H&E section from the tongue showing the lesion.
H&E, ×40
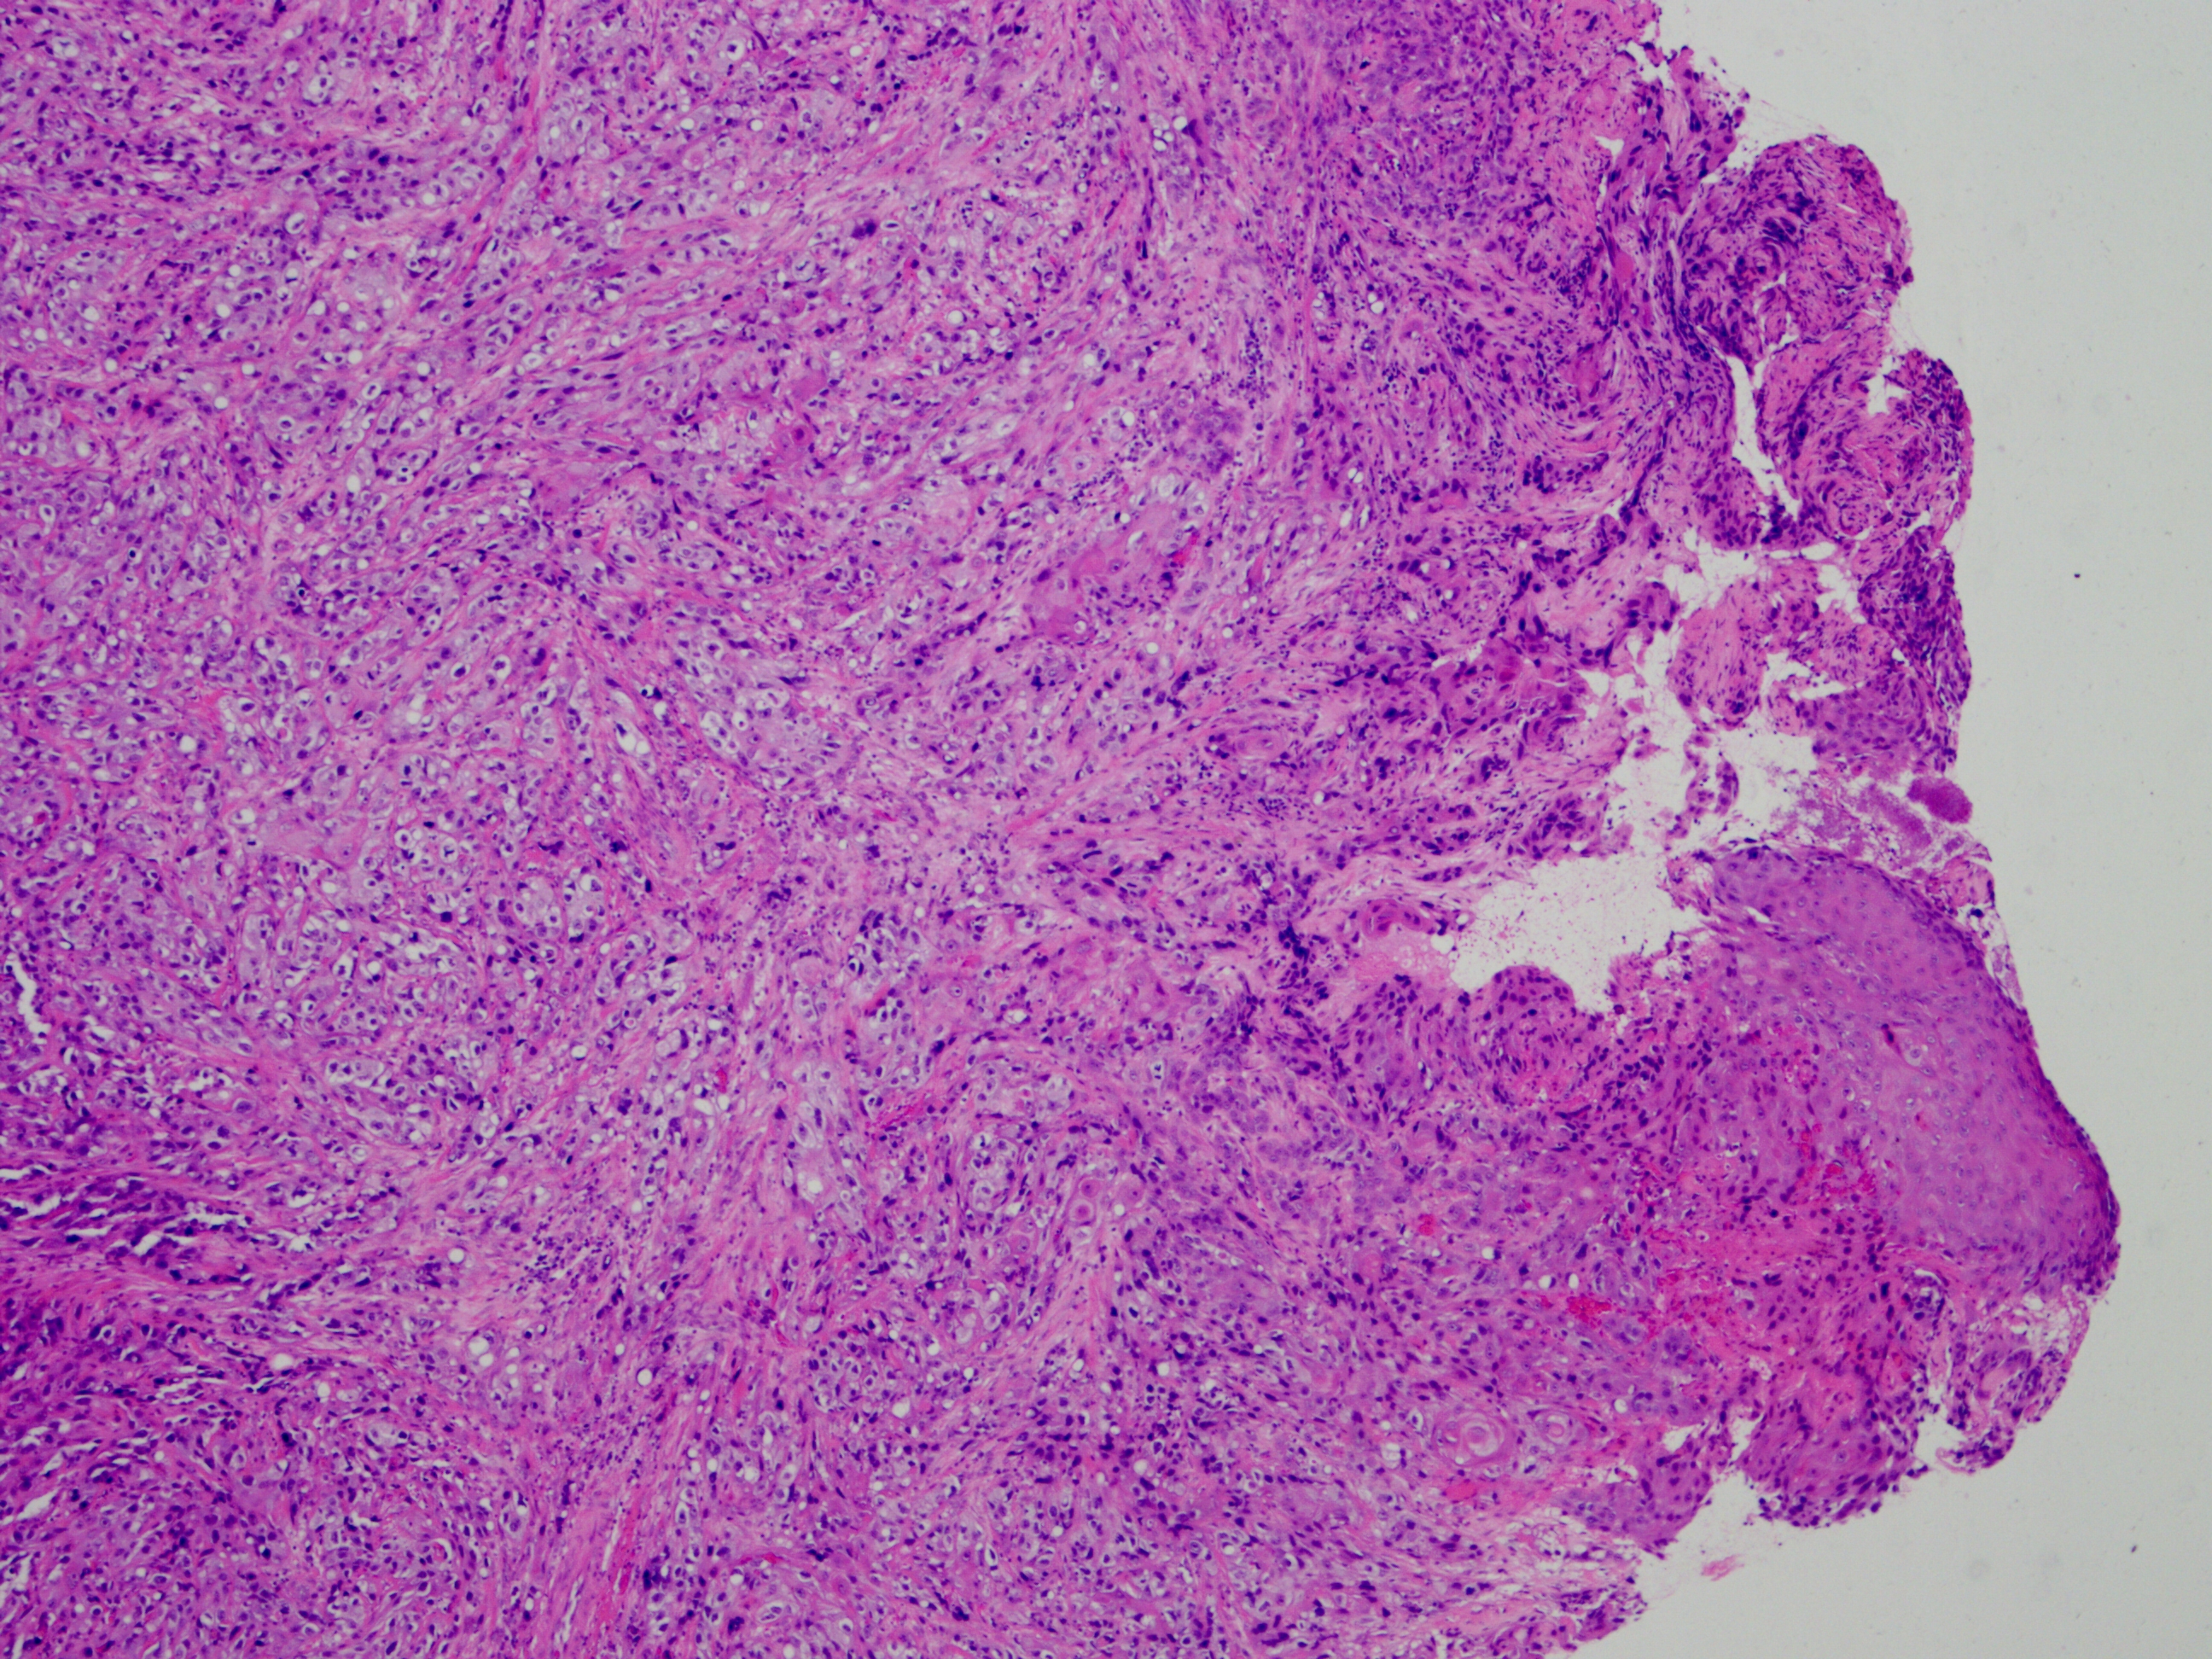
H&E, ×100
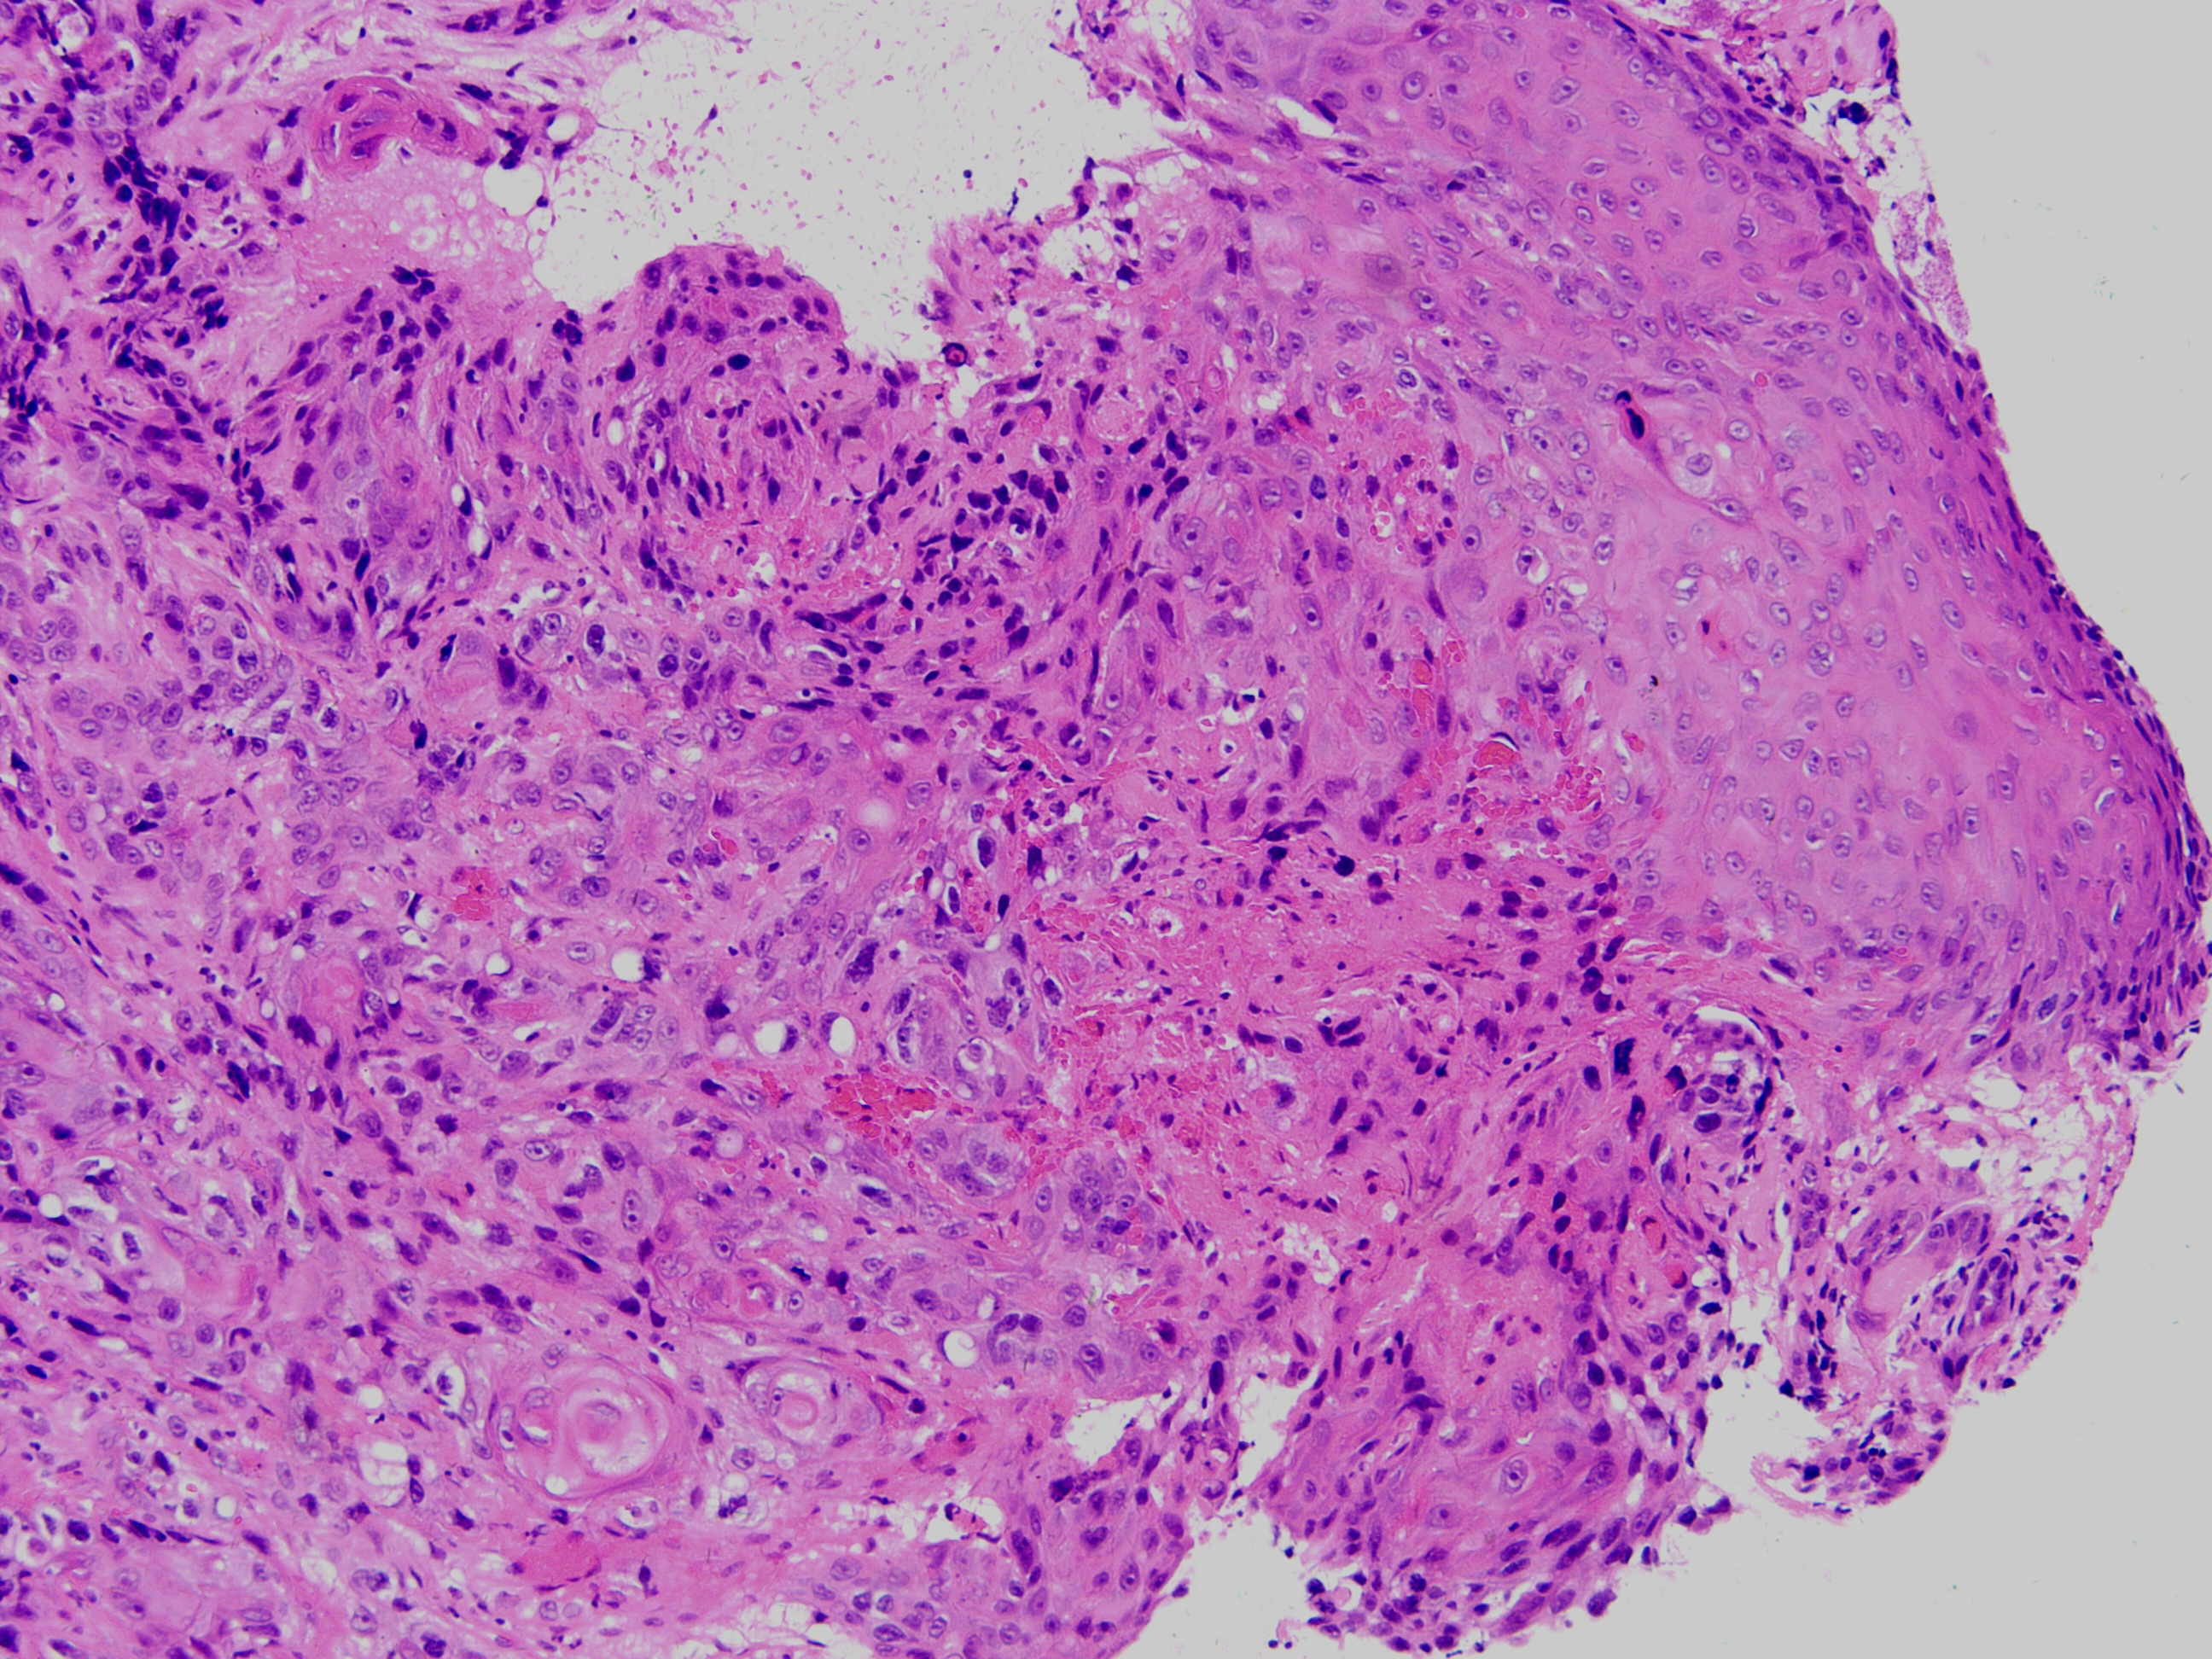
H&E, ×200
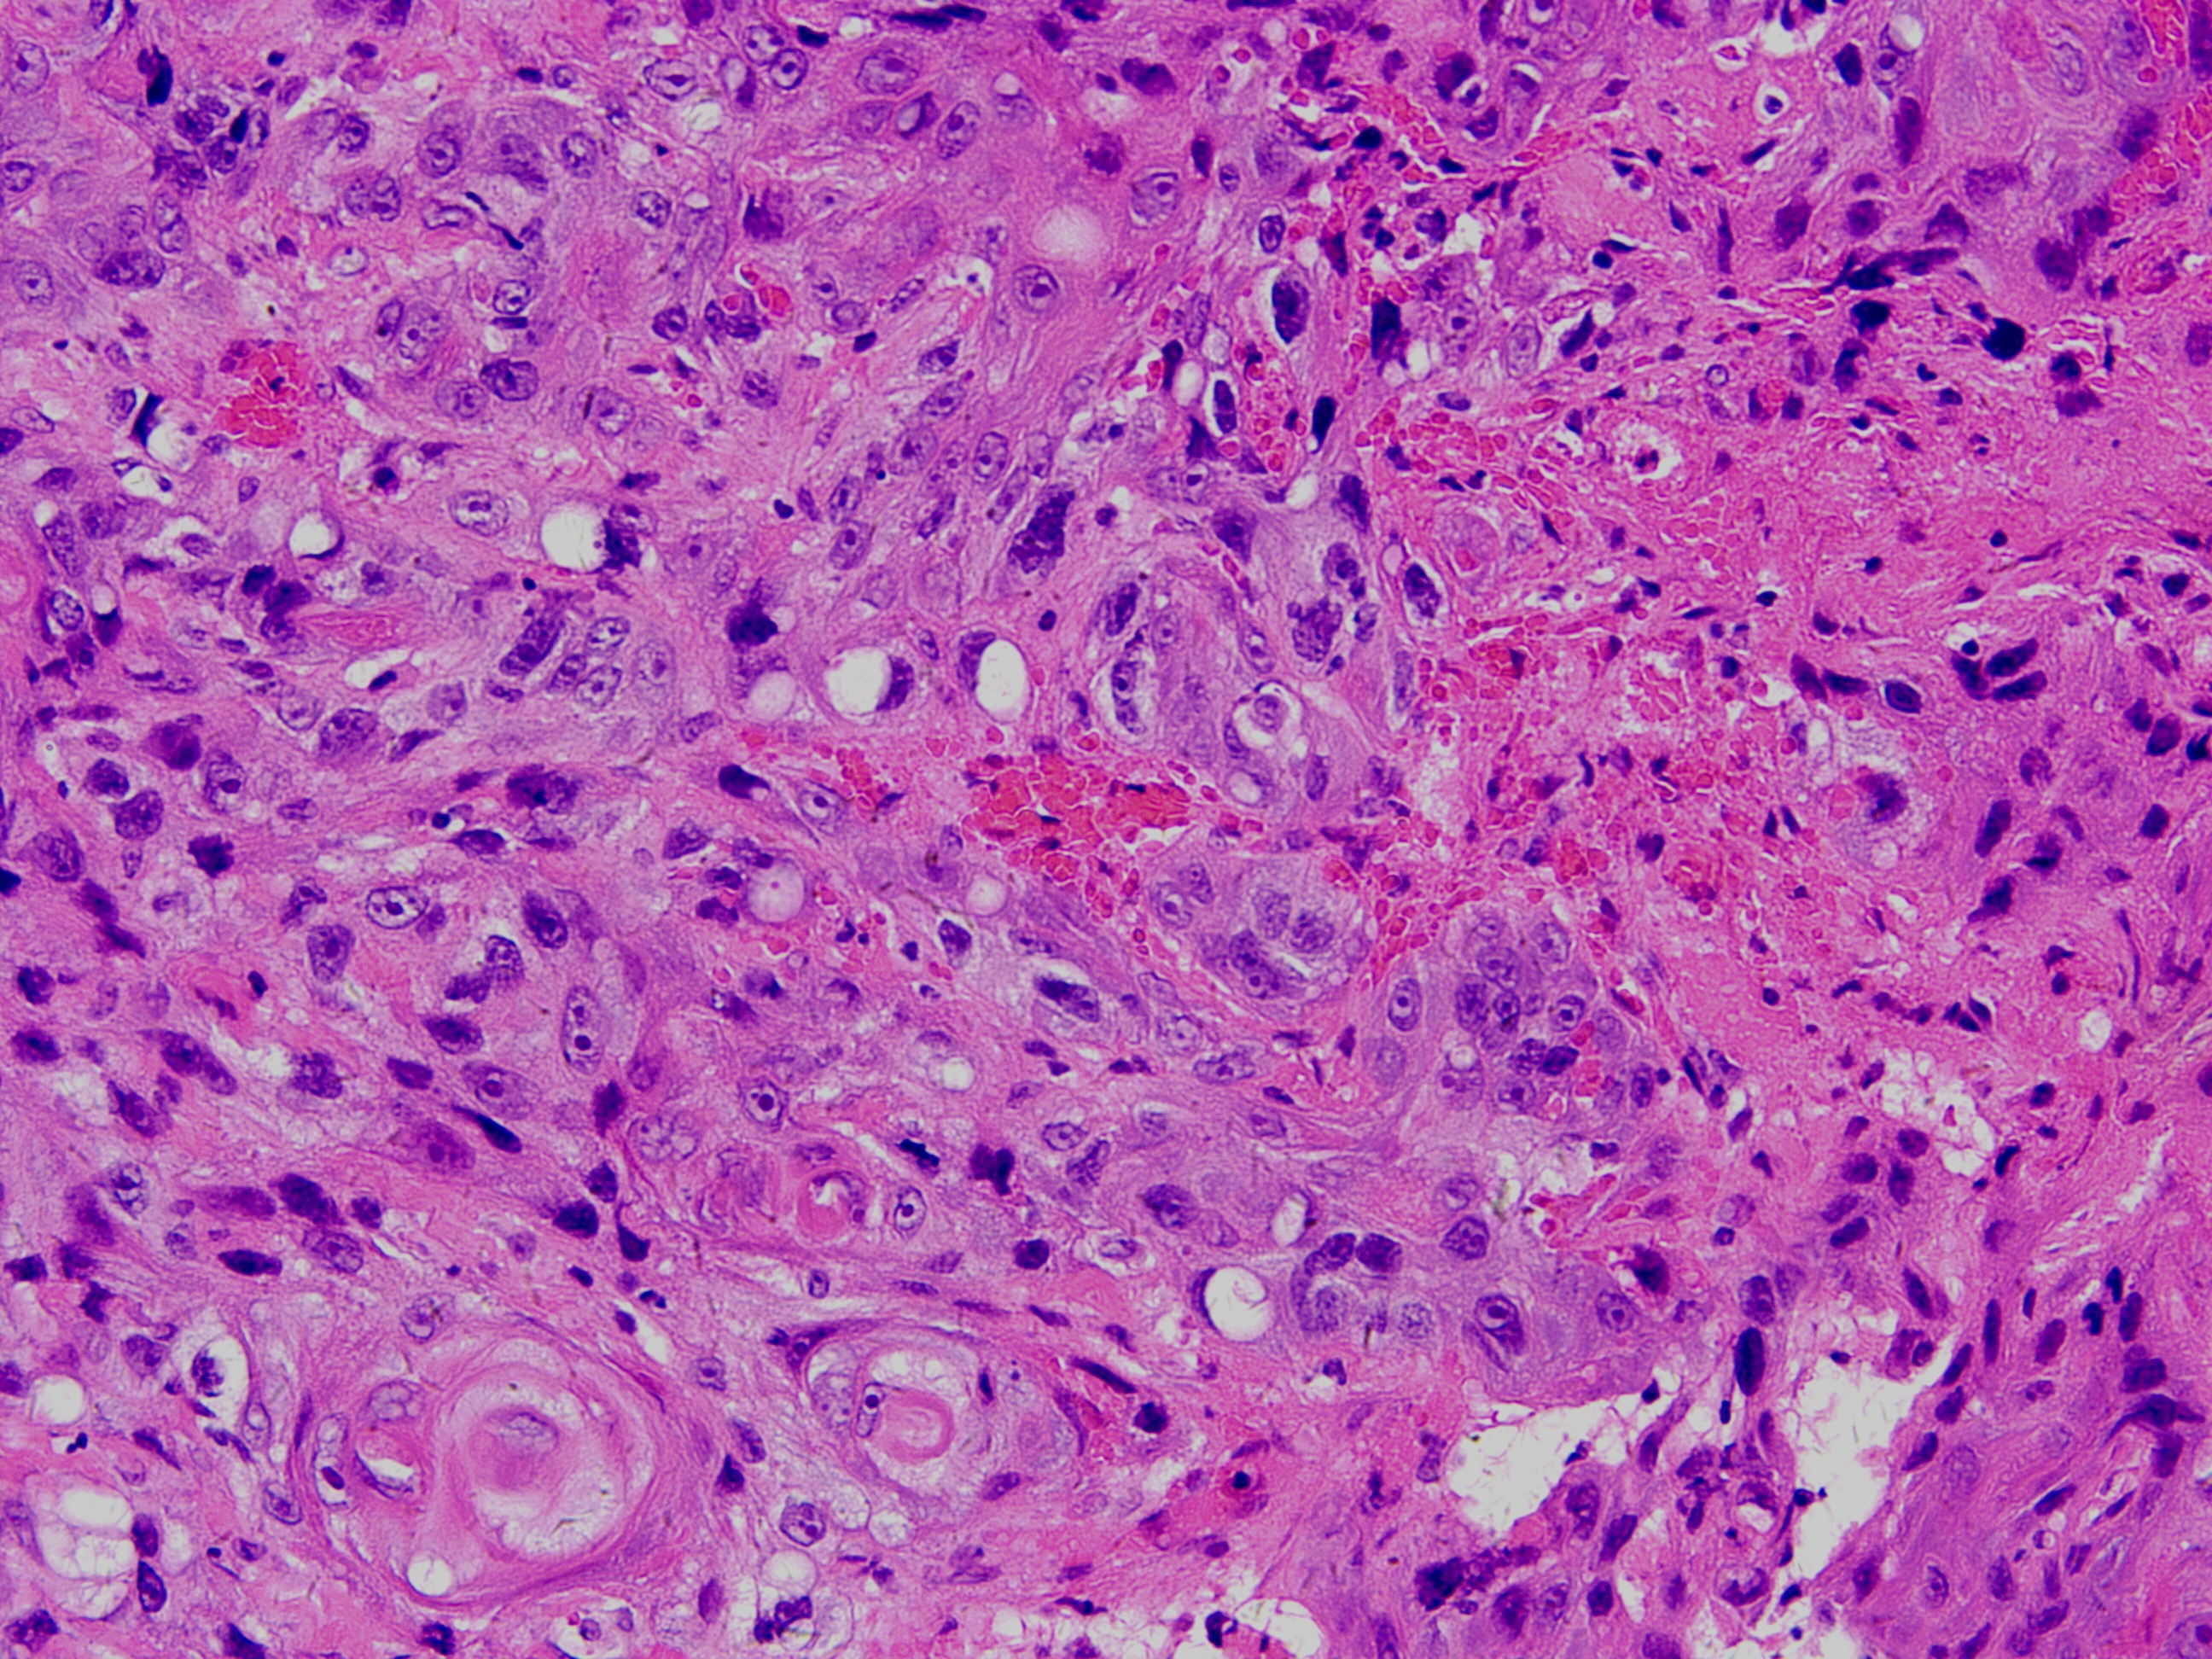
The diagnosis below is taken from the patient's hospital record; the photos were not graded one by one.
The diagnosis is squamous cell carcinoma (SCC), well differentiated.